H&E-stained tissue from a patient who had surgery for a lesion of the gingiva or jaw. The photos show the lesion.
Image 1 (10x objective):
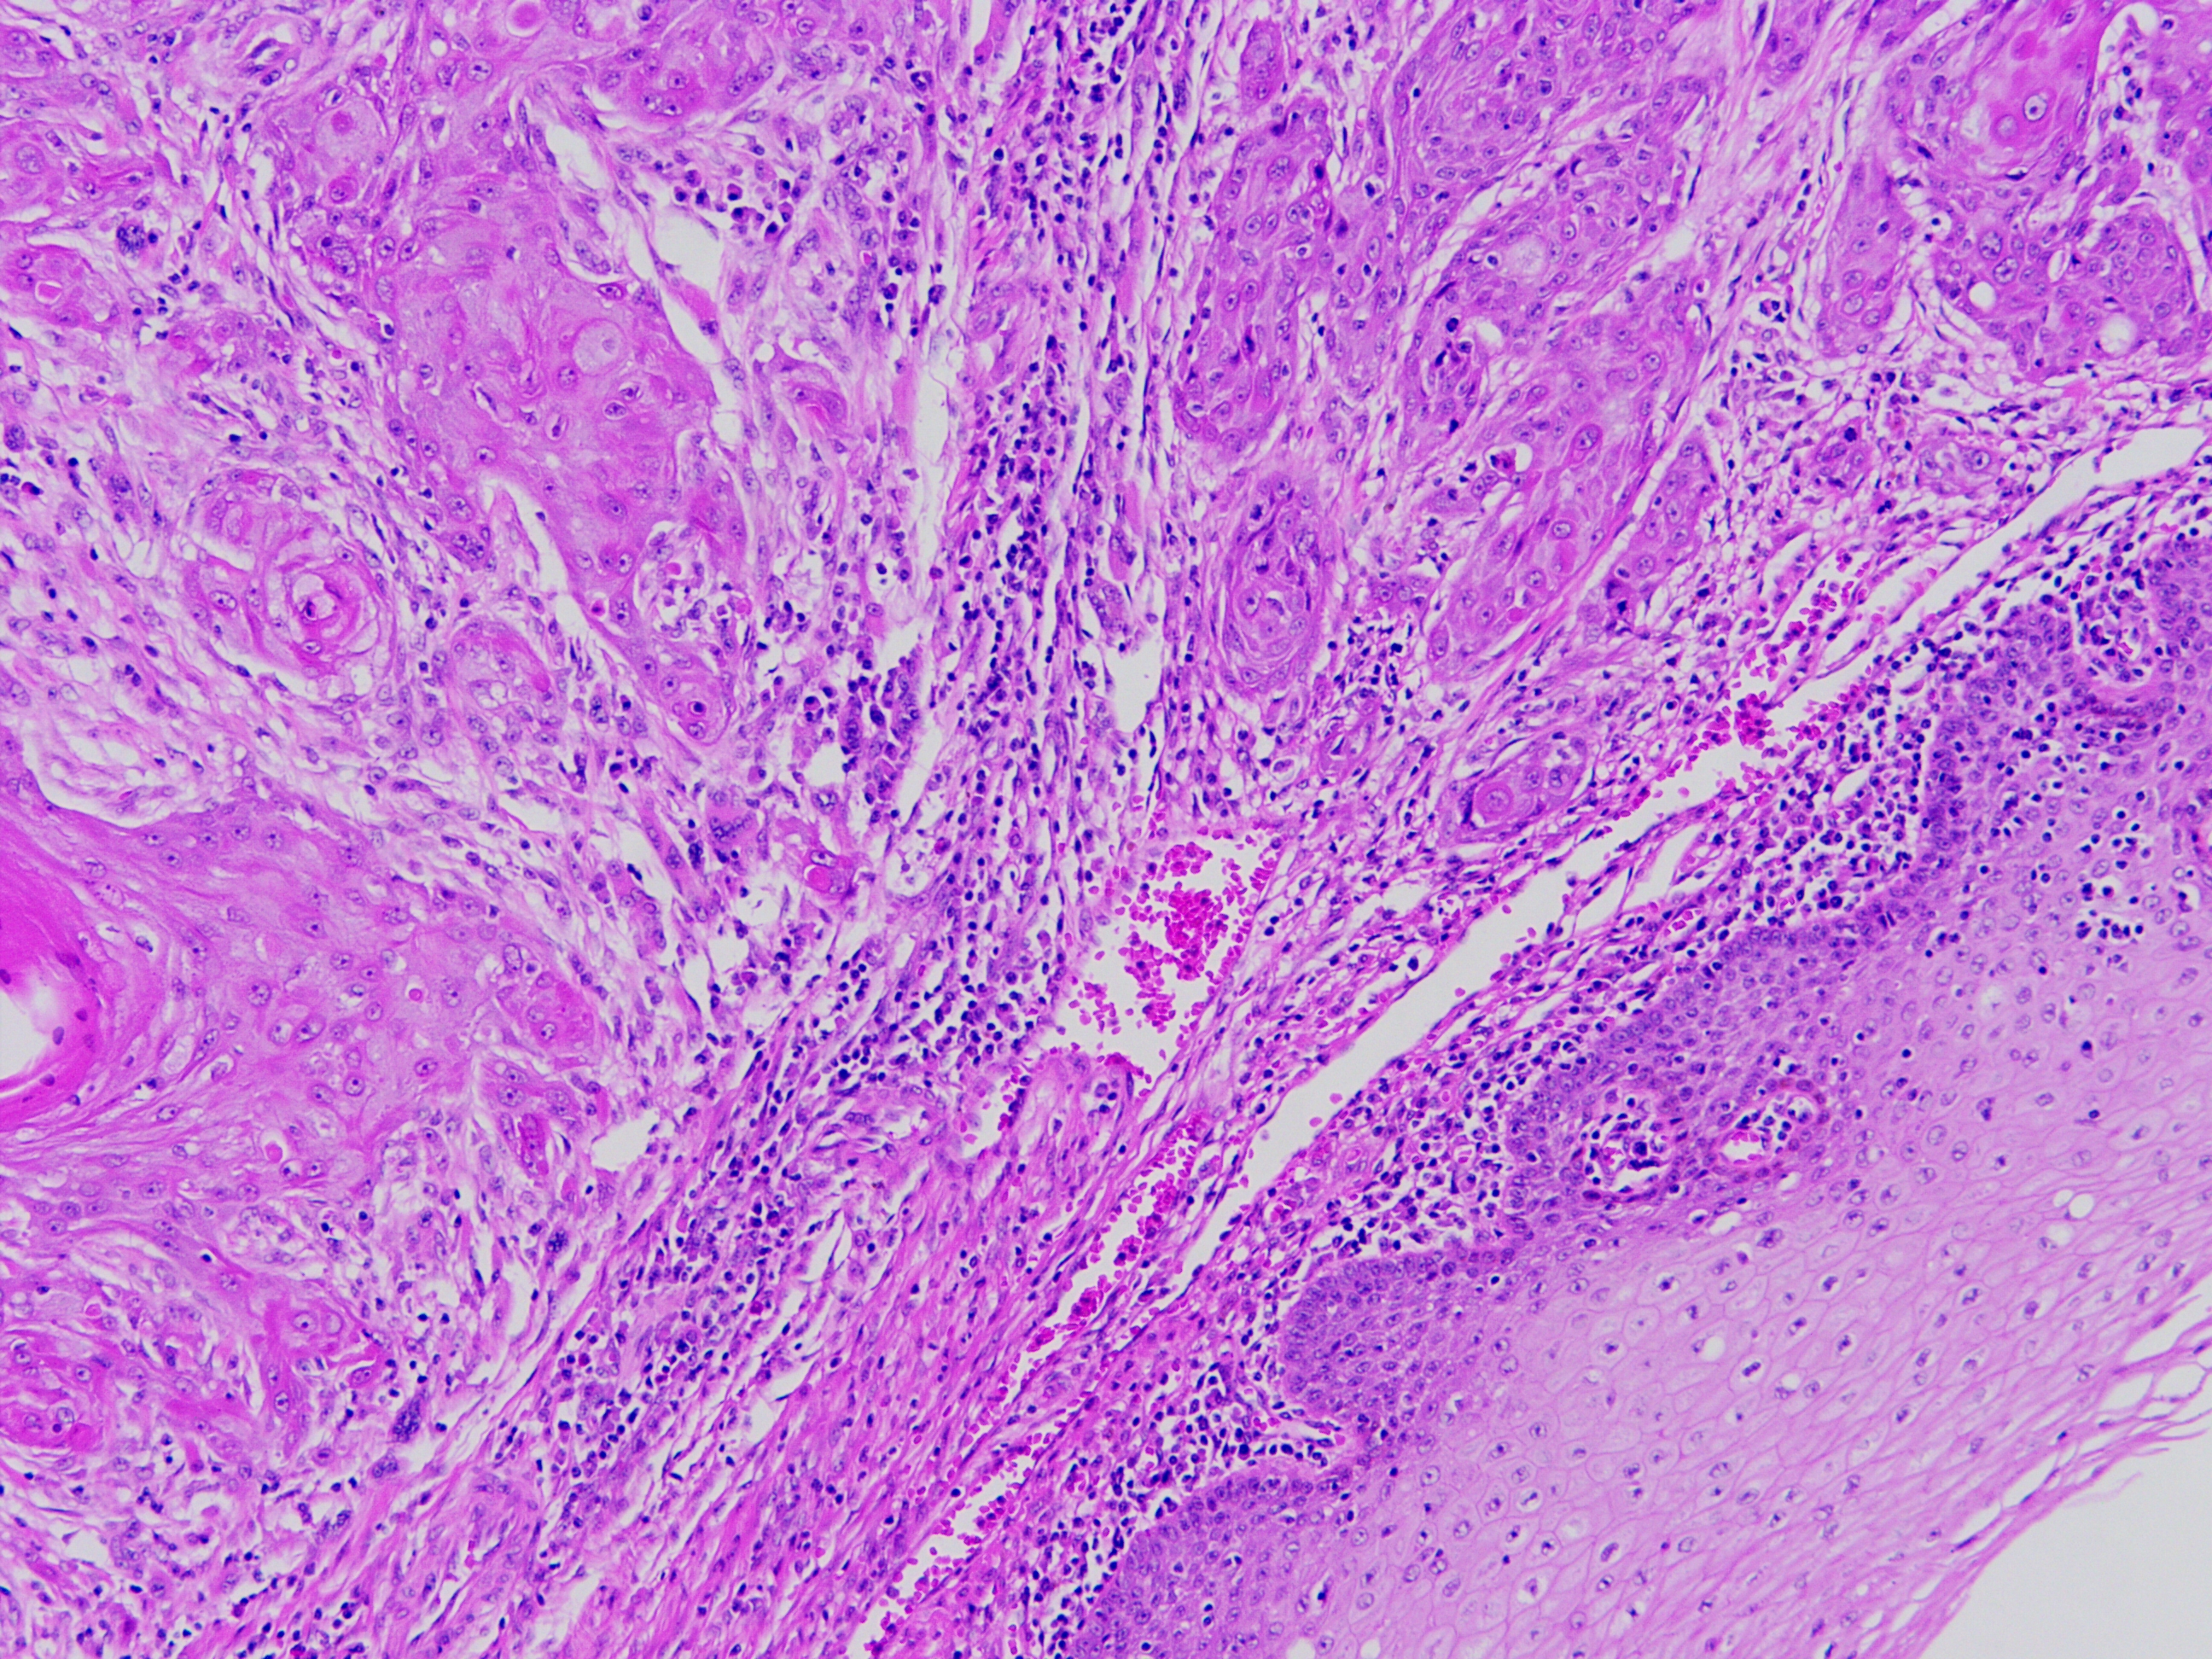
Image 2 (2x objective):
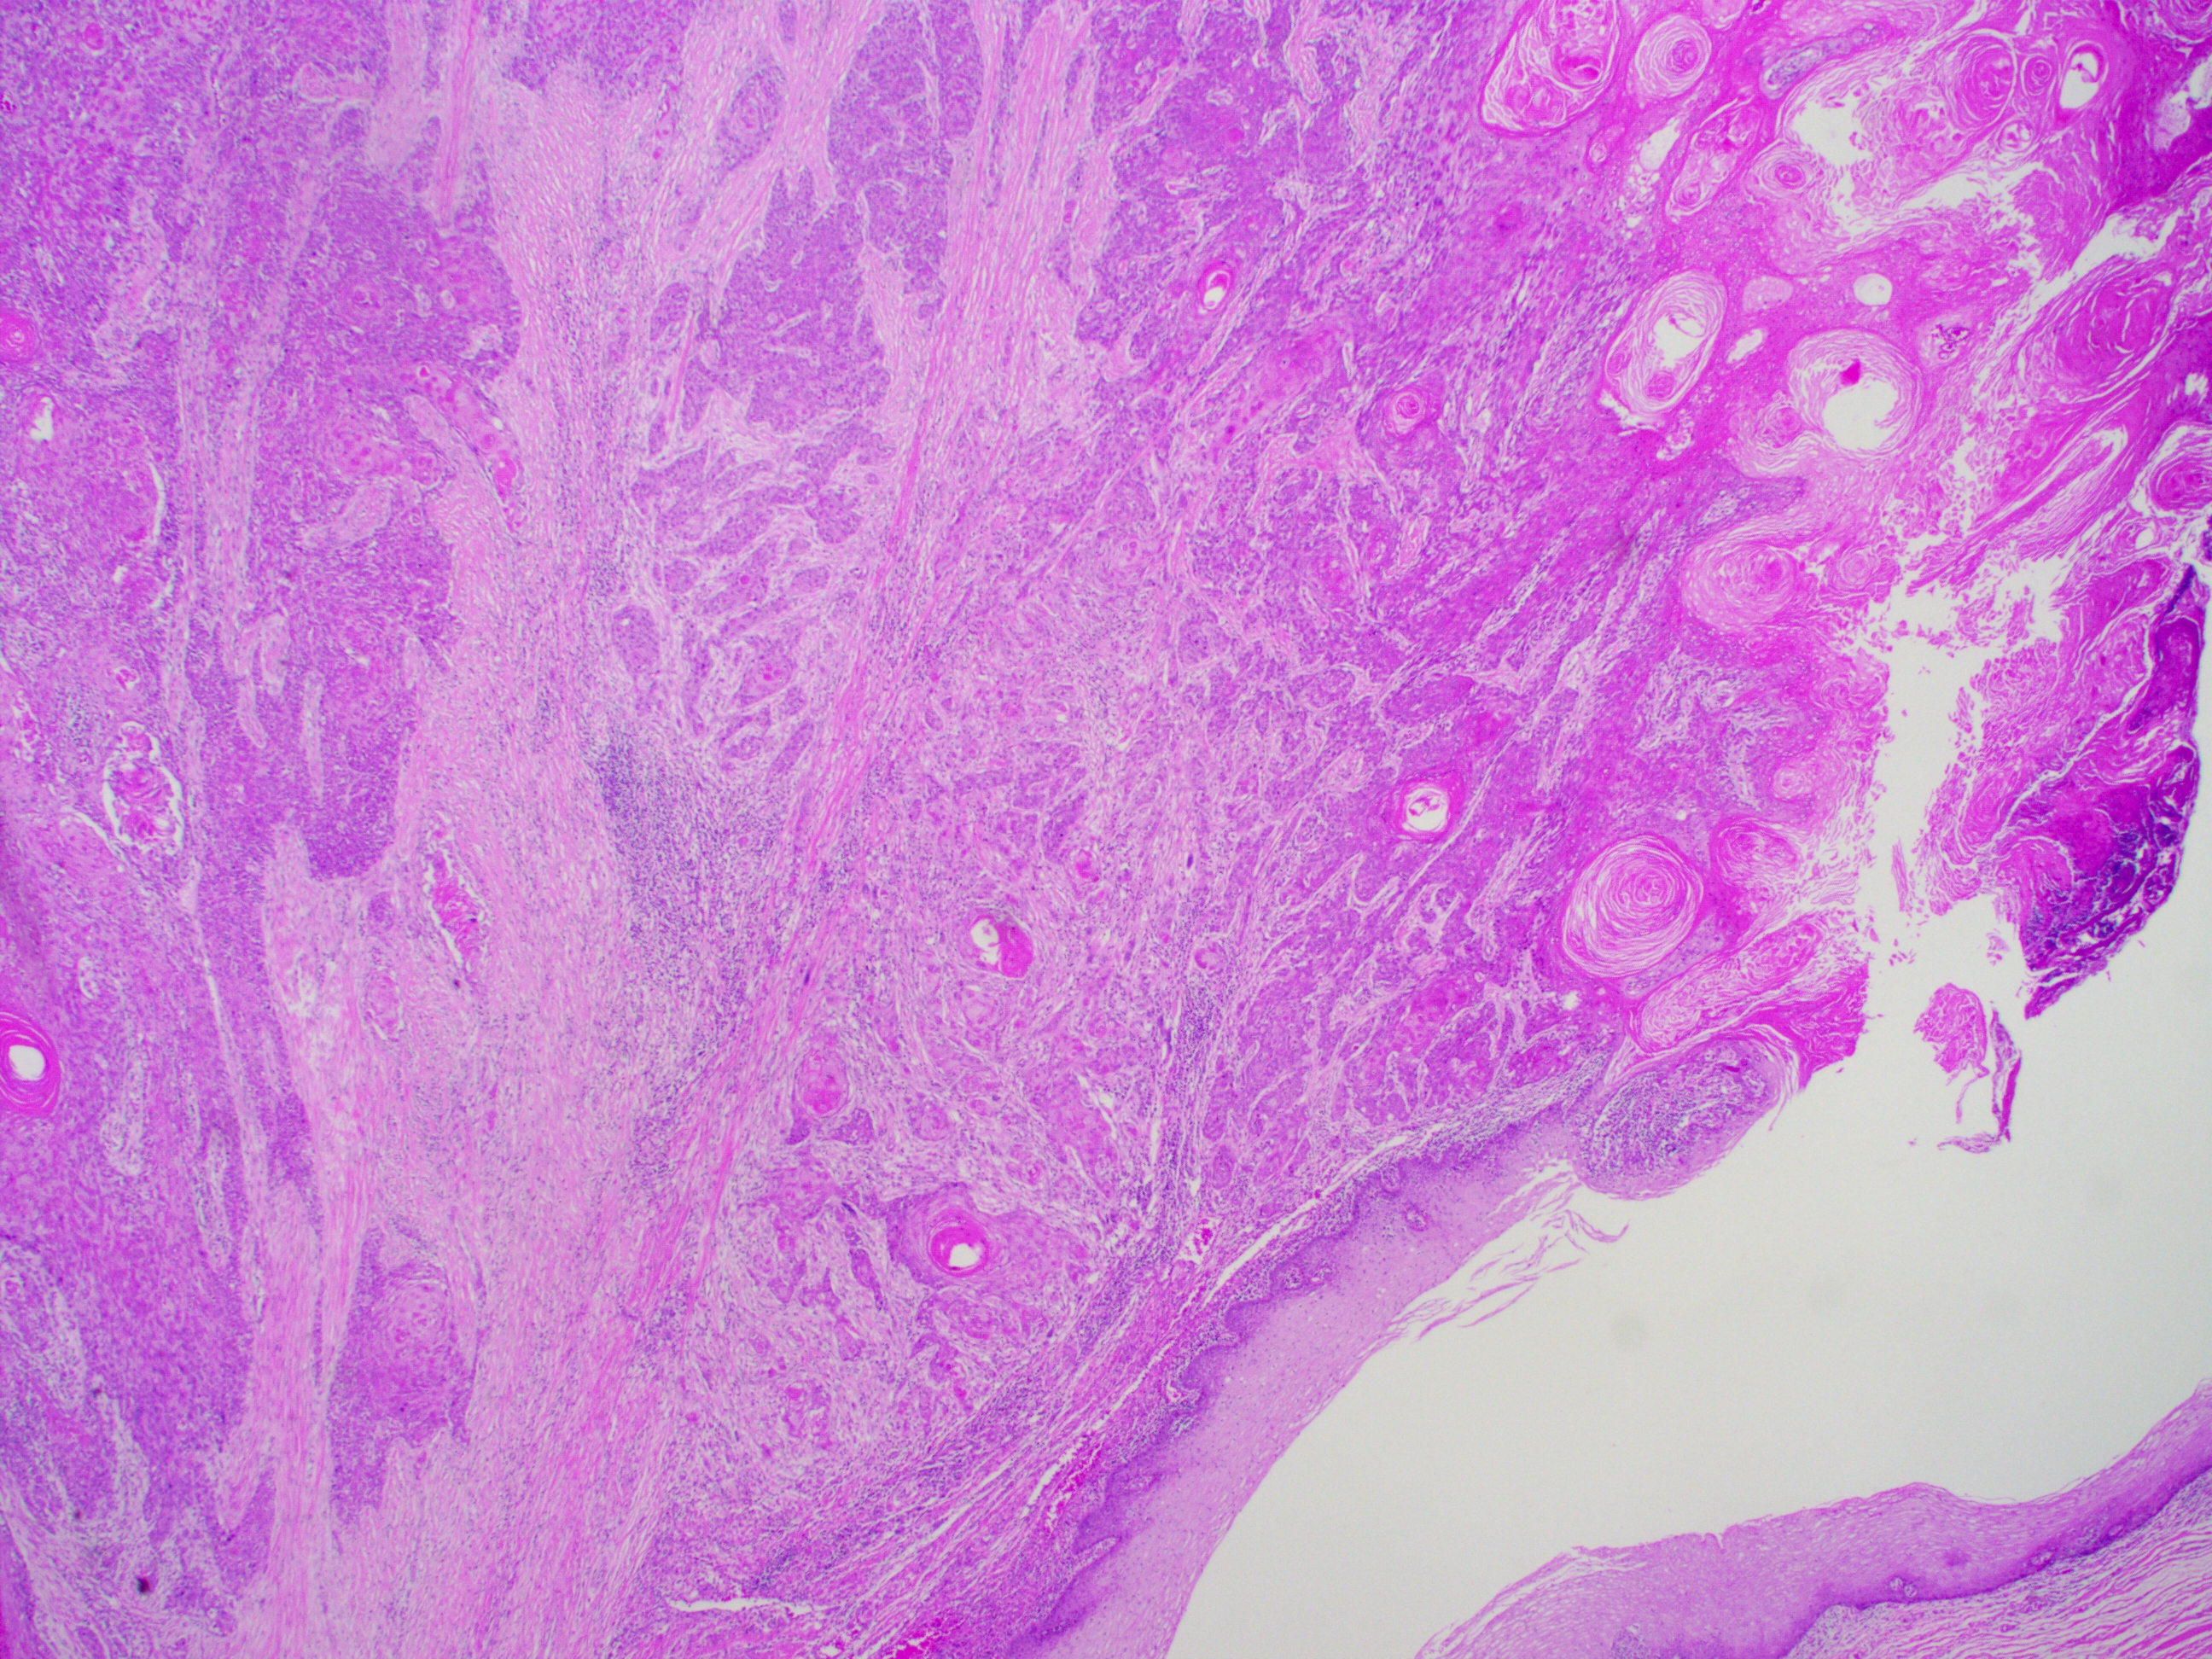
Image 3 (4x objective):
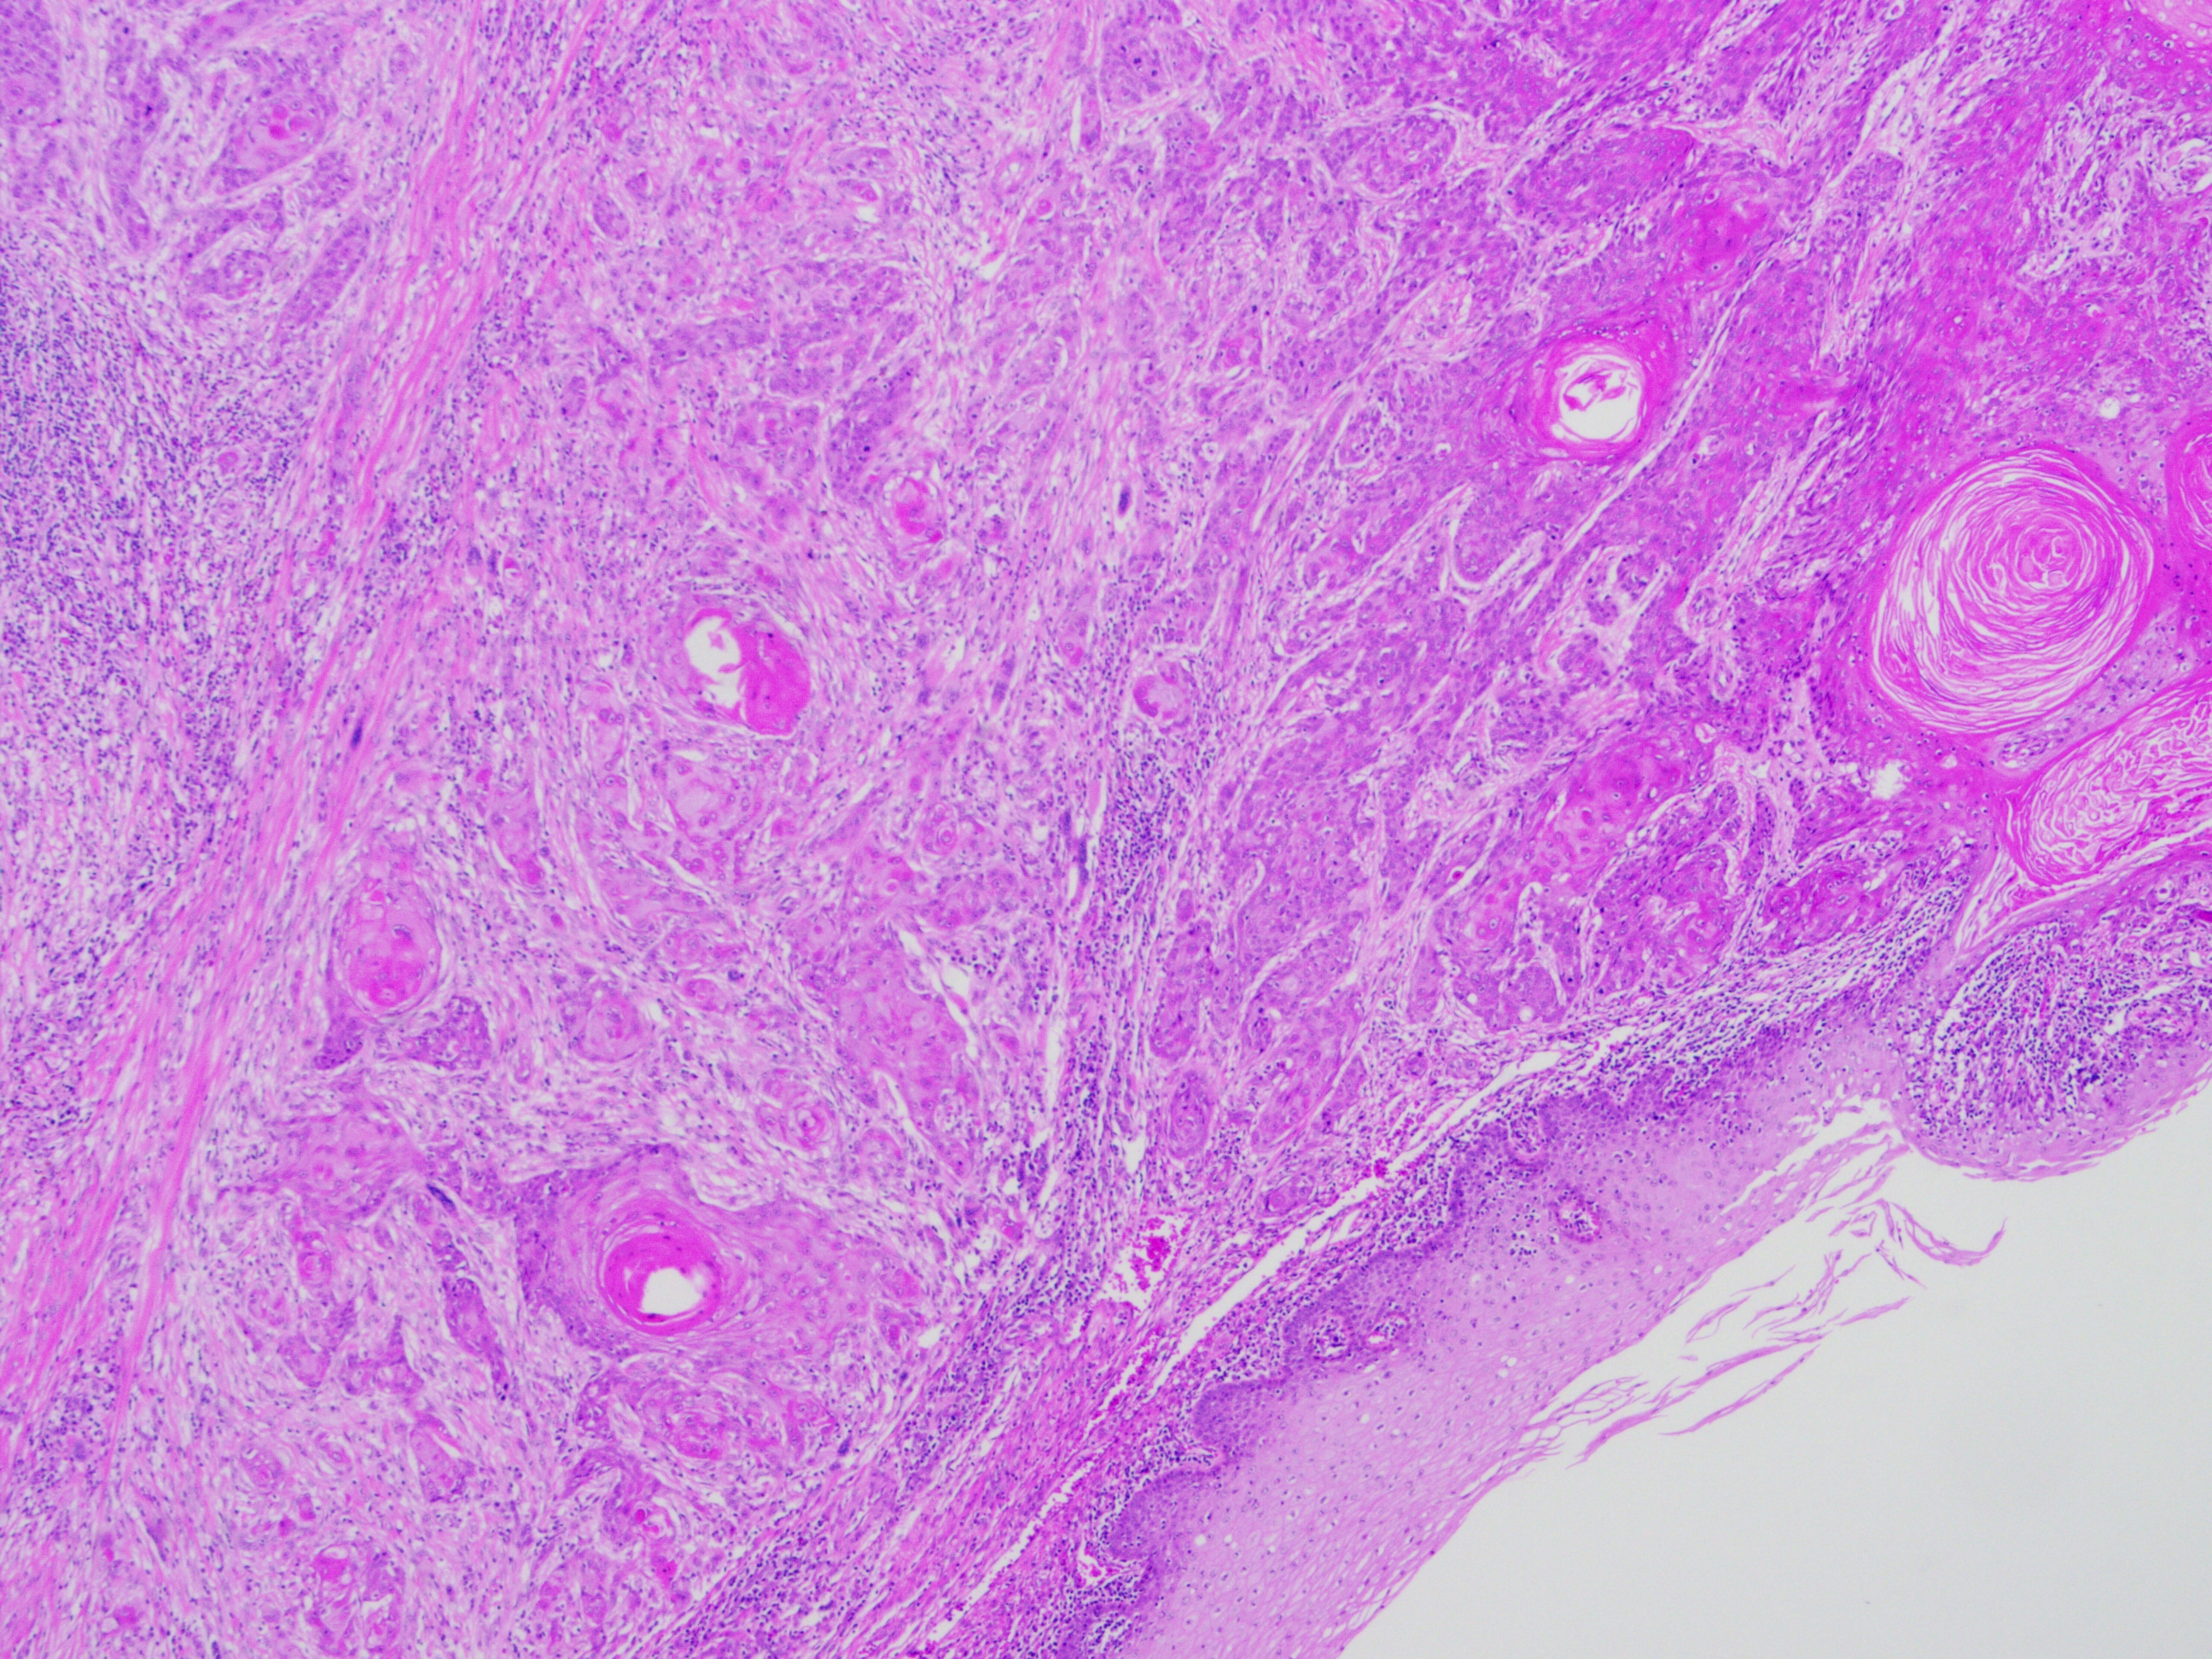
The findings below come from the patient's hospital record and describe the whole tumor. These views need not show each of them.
{
  "diagnosis": "oral squamous cell carcinoma",
  "differentiation": "moderately differentiated",
  "recorded_in_chart": {
    "vascular_invasion": false,
    "perineural_invasion": false,
    "lymph_node_metastasis": false,
    "resection_margin": "negative"
  }
}